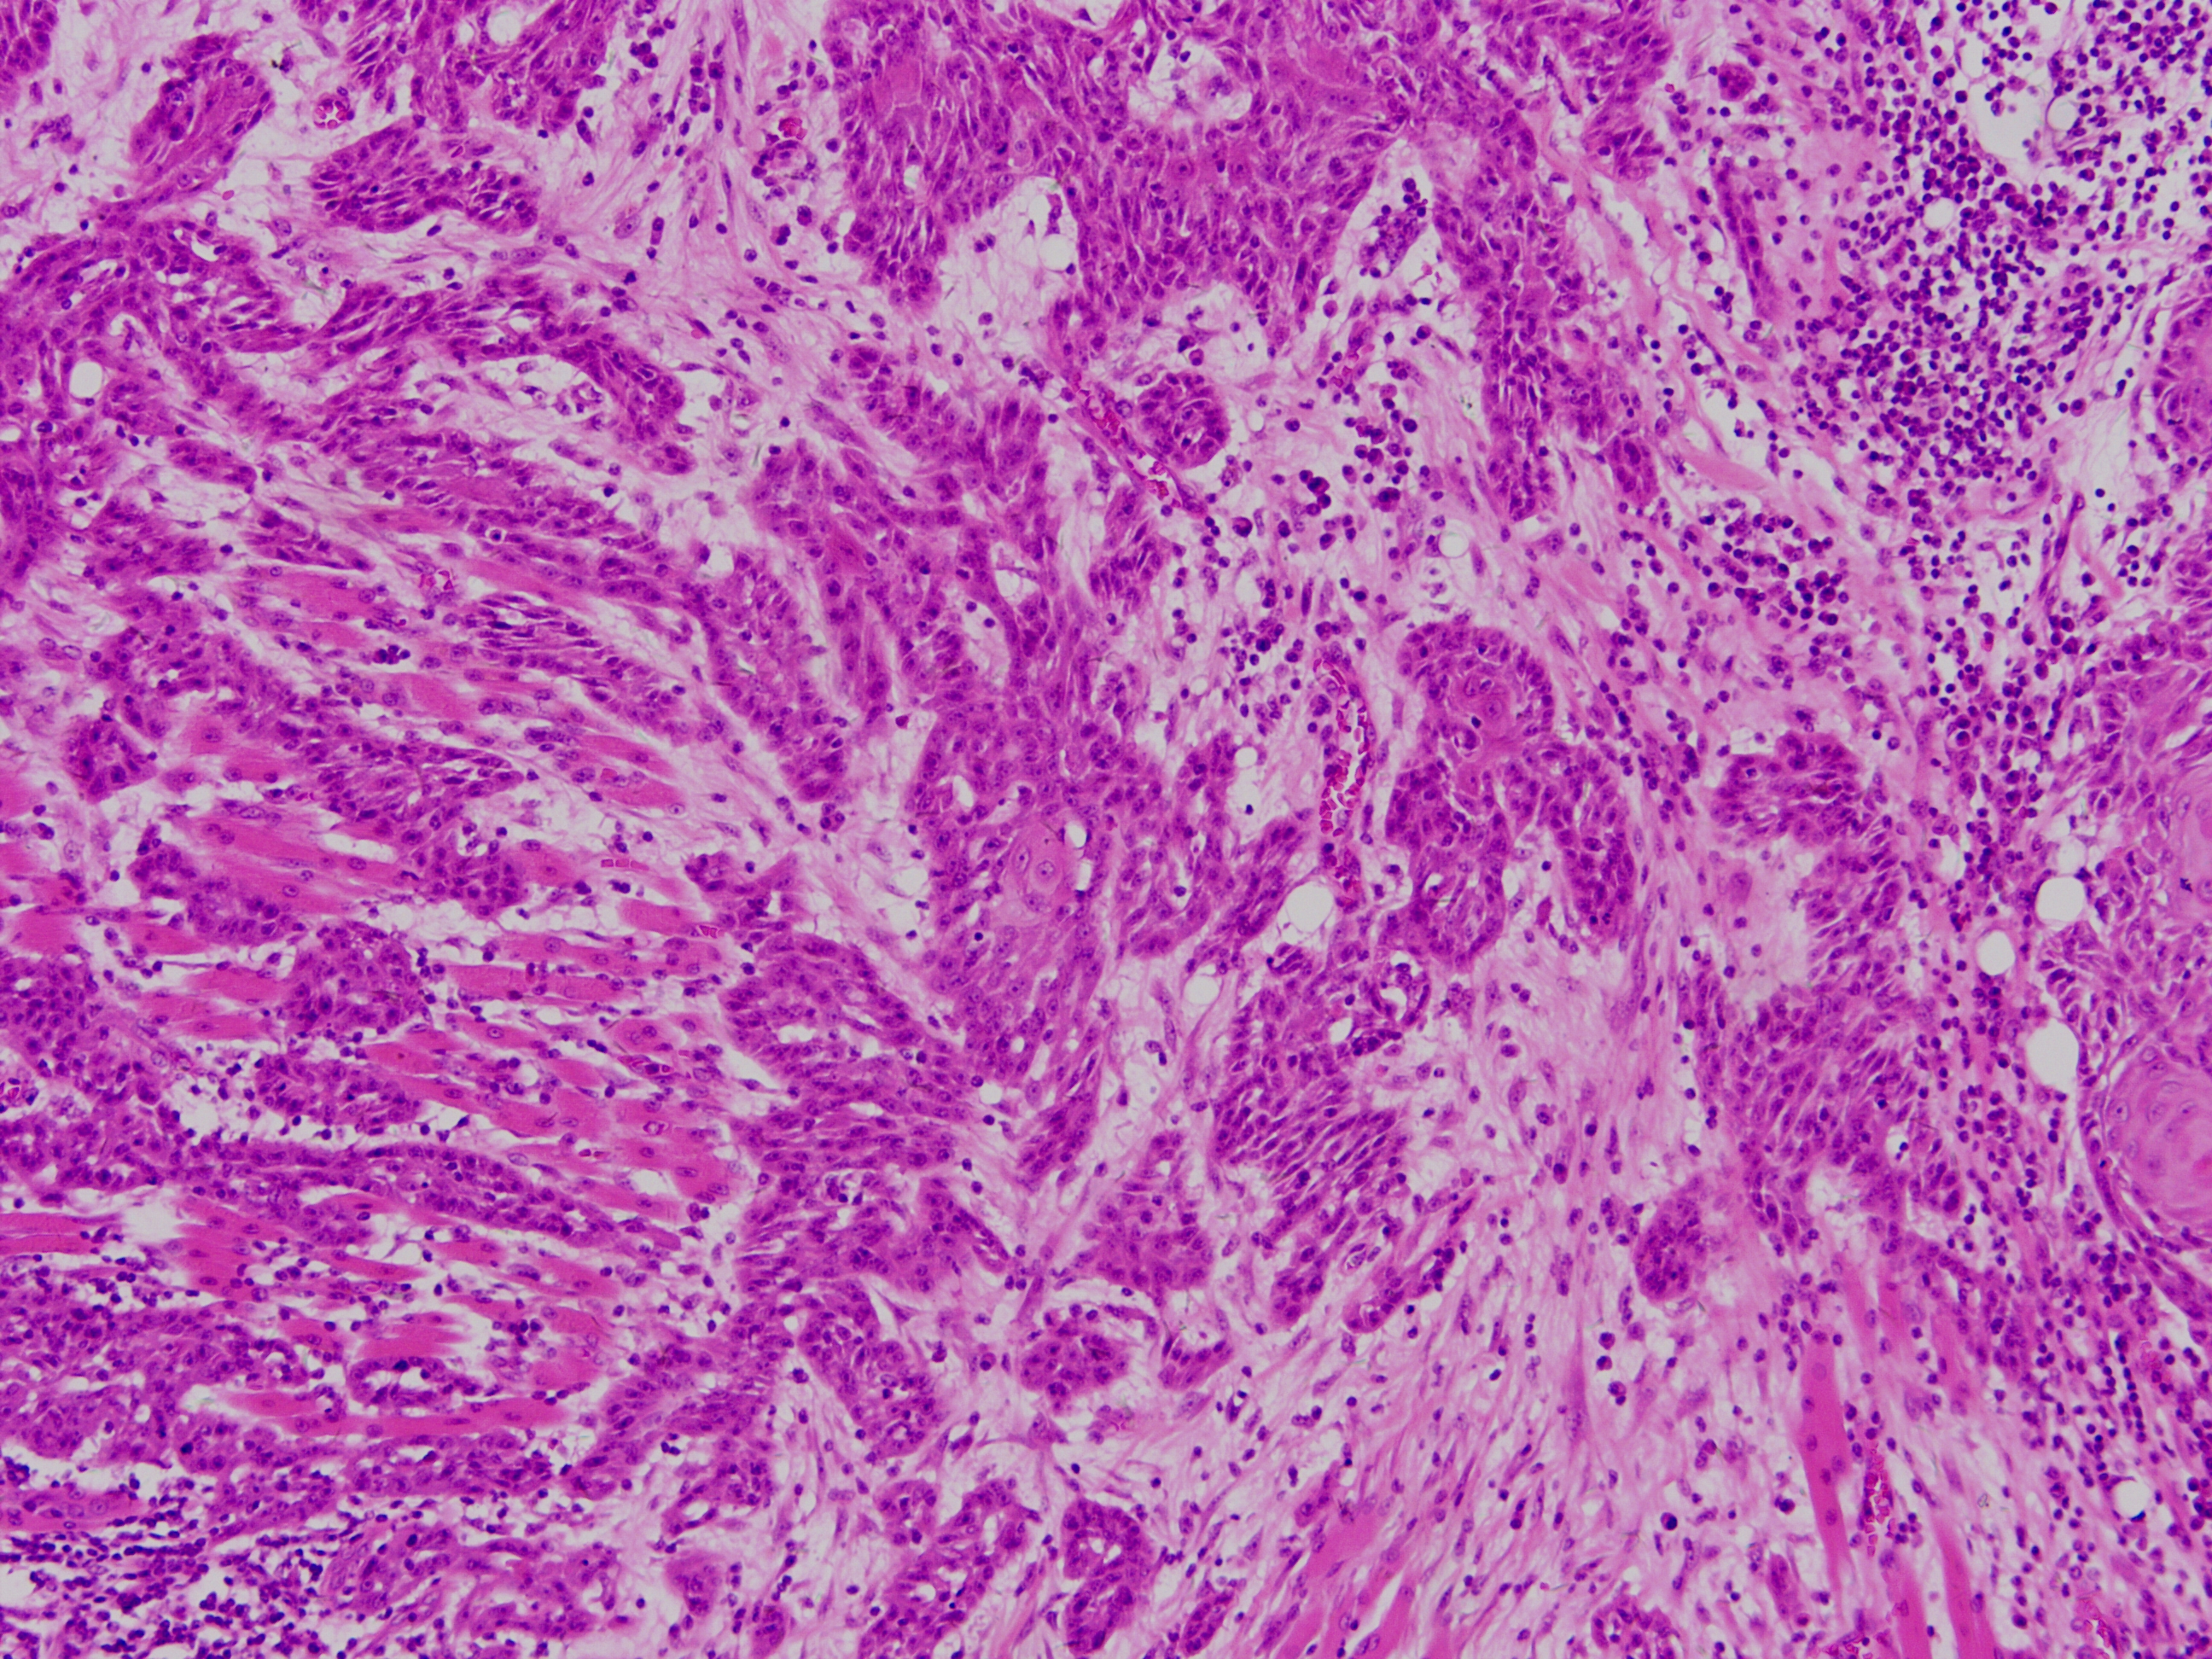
View 1: 10x objective.
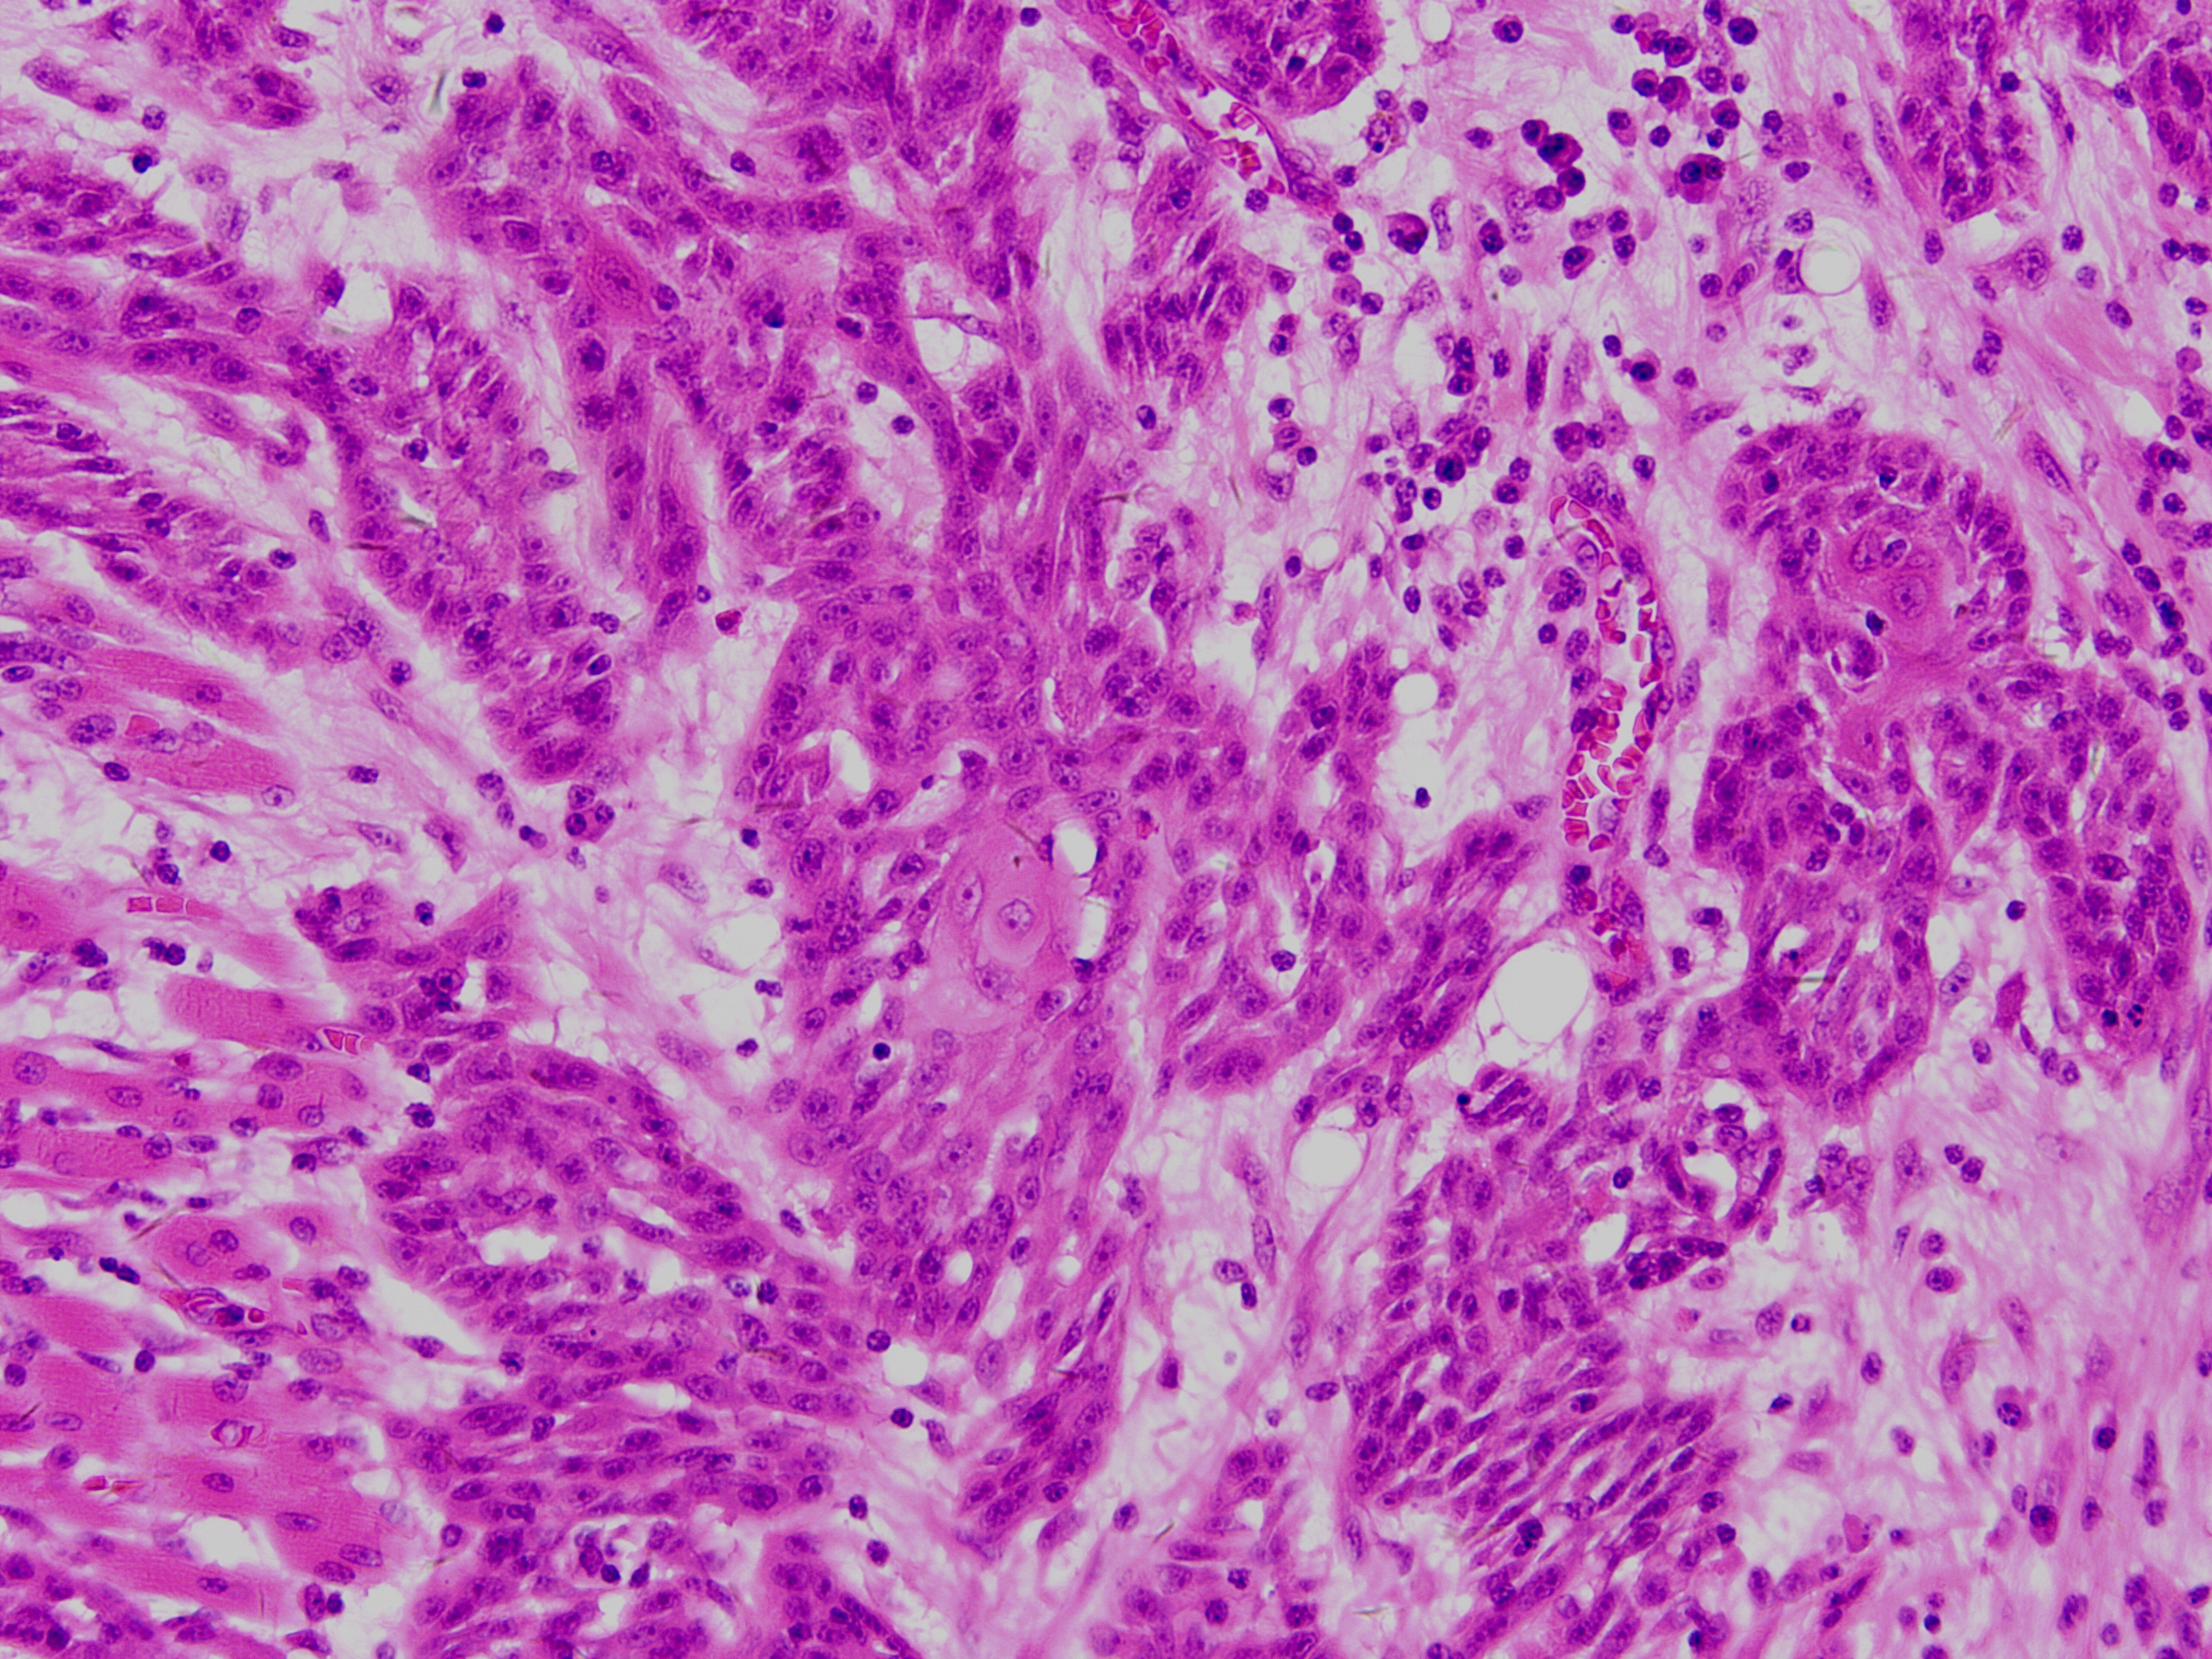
View 2: 20x objective.
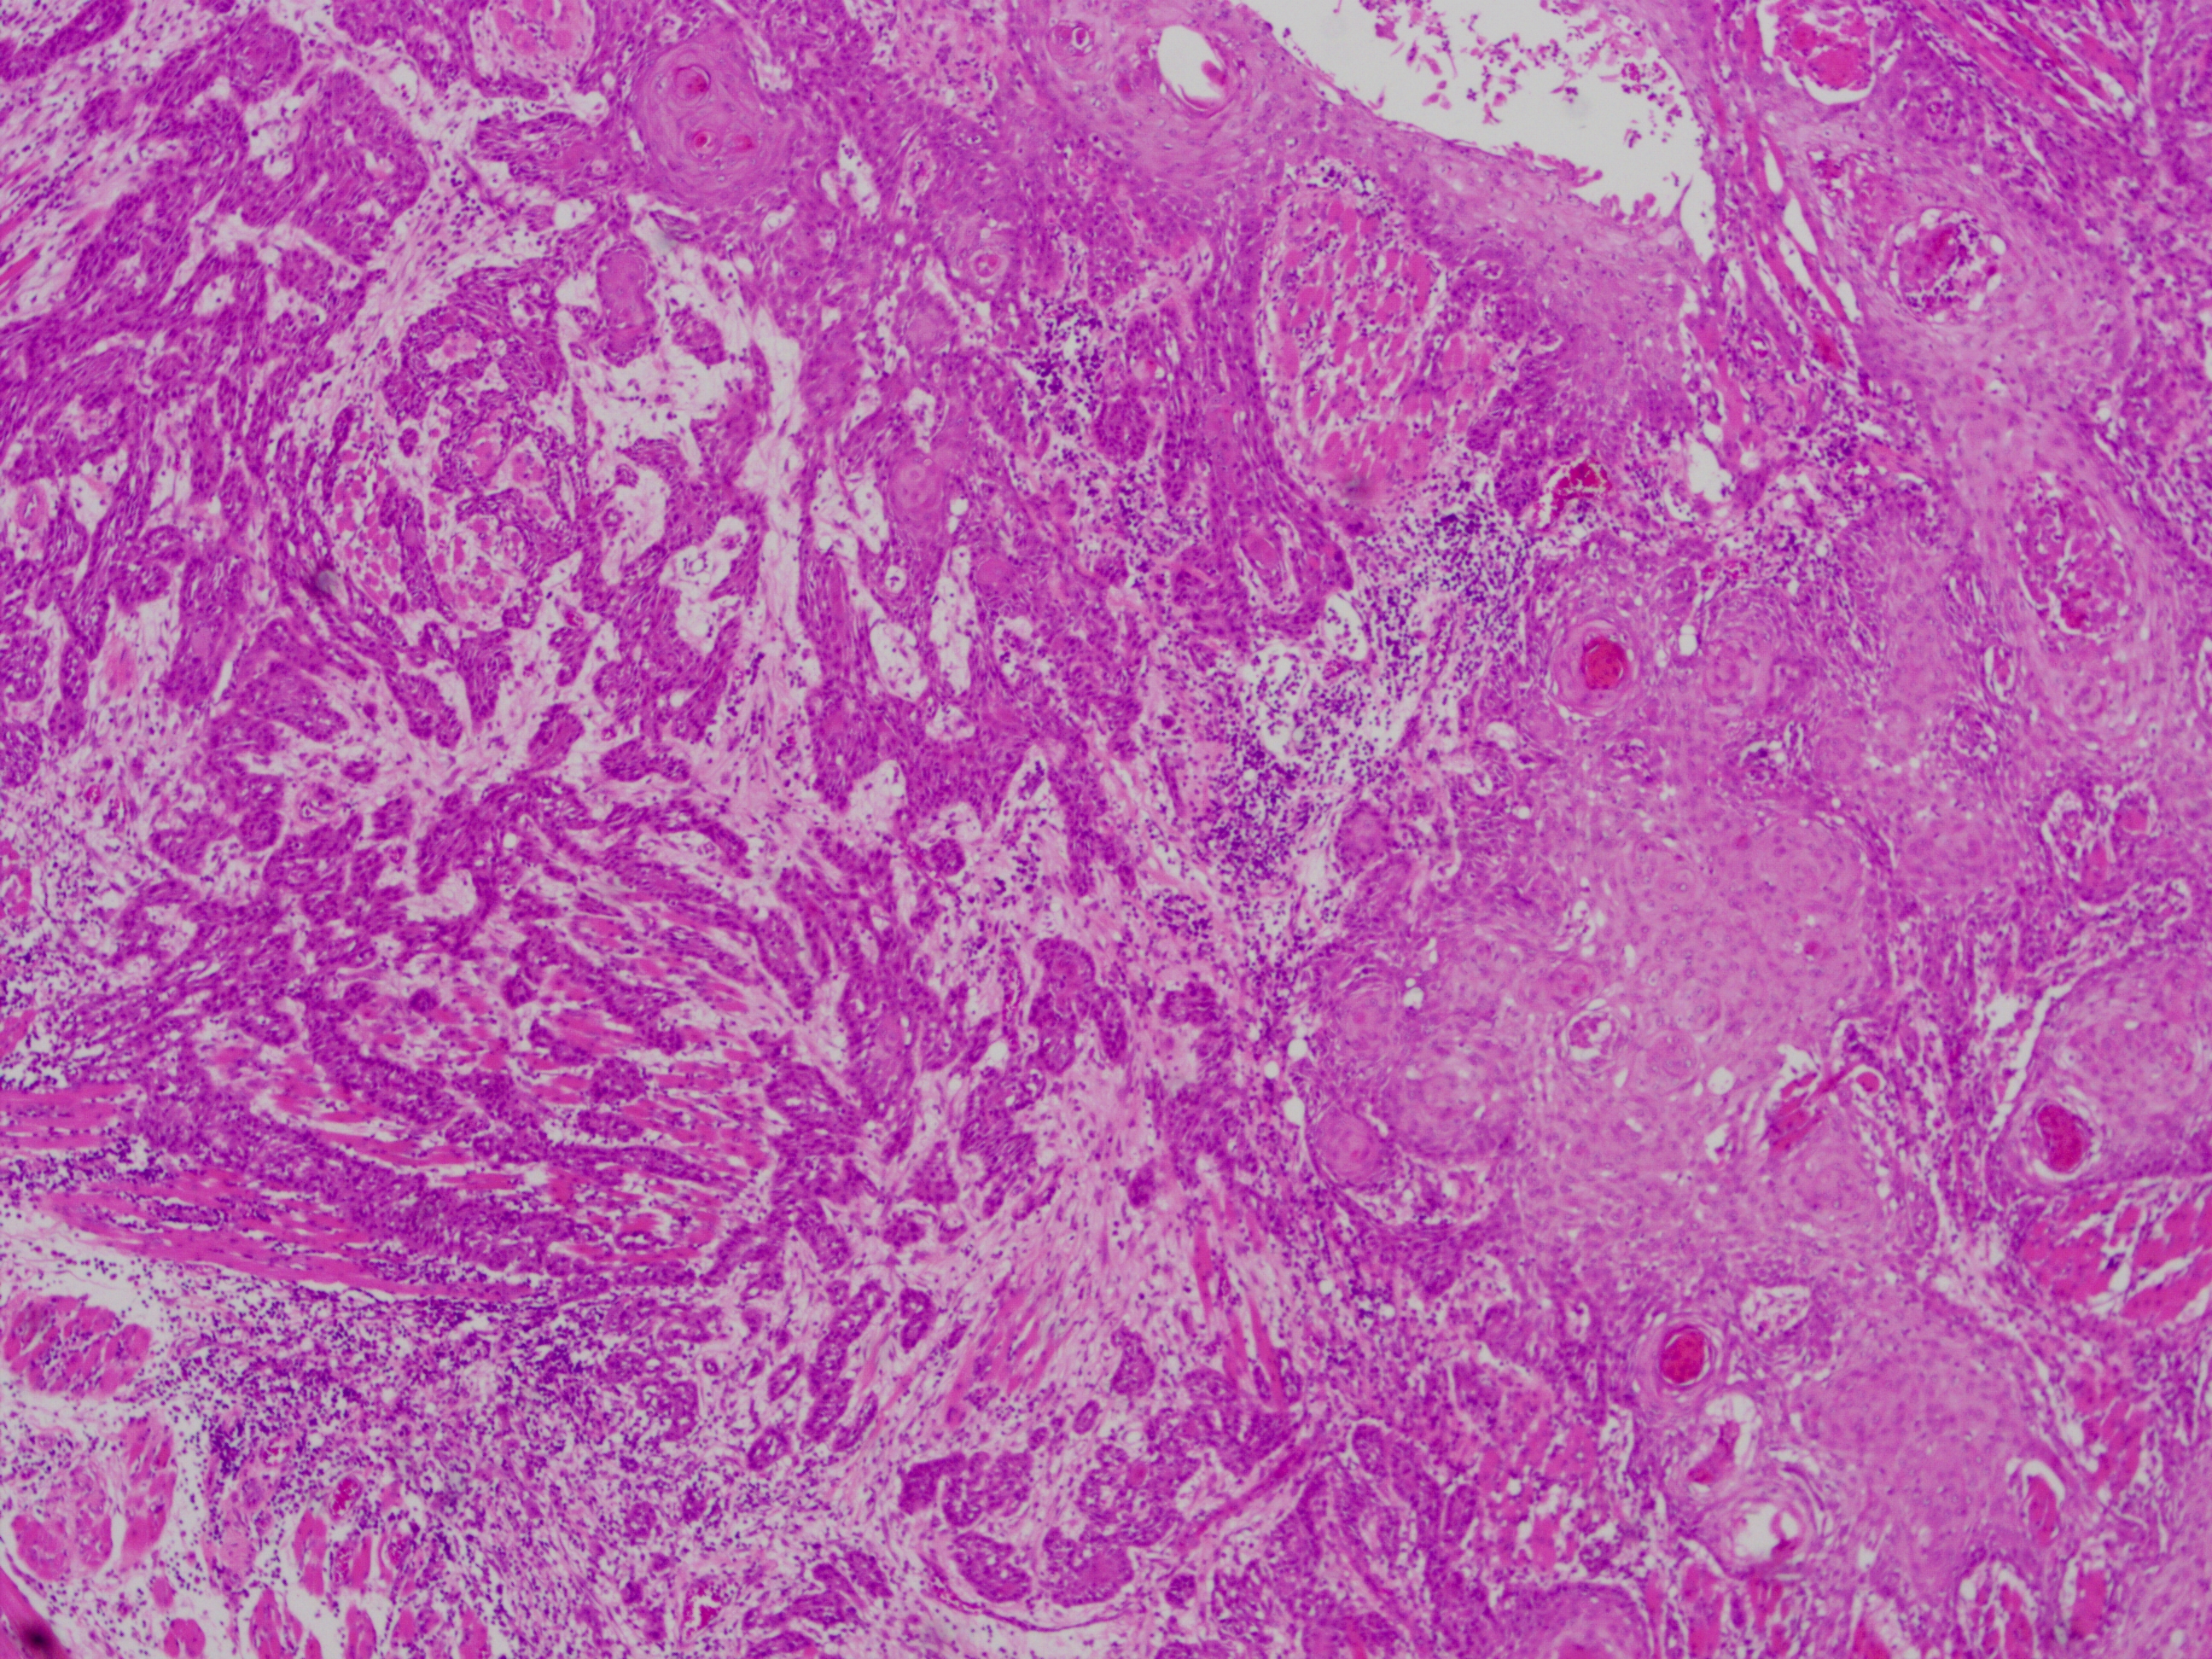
View 3: 4x objective.
Three views of one area: a lesion removed from the tongue, stained with H&E, showing the core of the tumor.
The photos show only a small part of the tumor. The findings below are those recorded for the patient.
The tumor was diagnosed as moderately differentiated squamous cell carcinoma of the tongue. Recorded findings include metastasis to head and neck lymph nodes. There is no record of perineural invasion or intravascular tumor emboli. The record gives the surgical margin as clear of tumor.